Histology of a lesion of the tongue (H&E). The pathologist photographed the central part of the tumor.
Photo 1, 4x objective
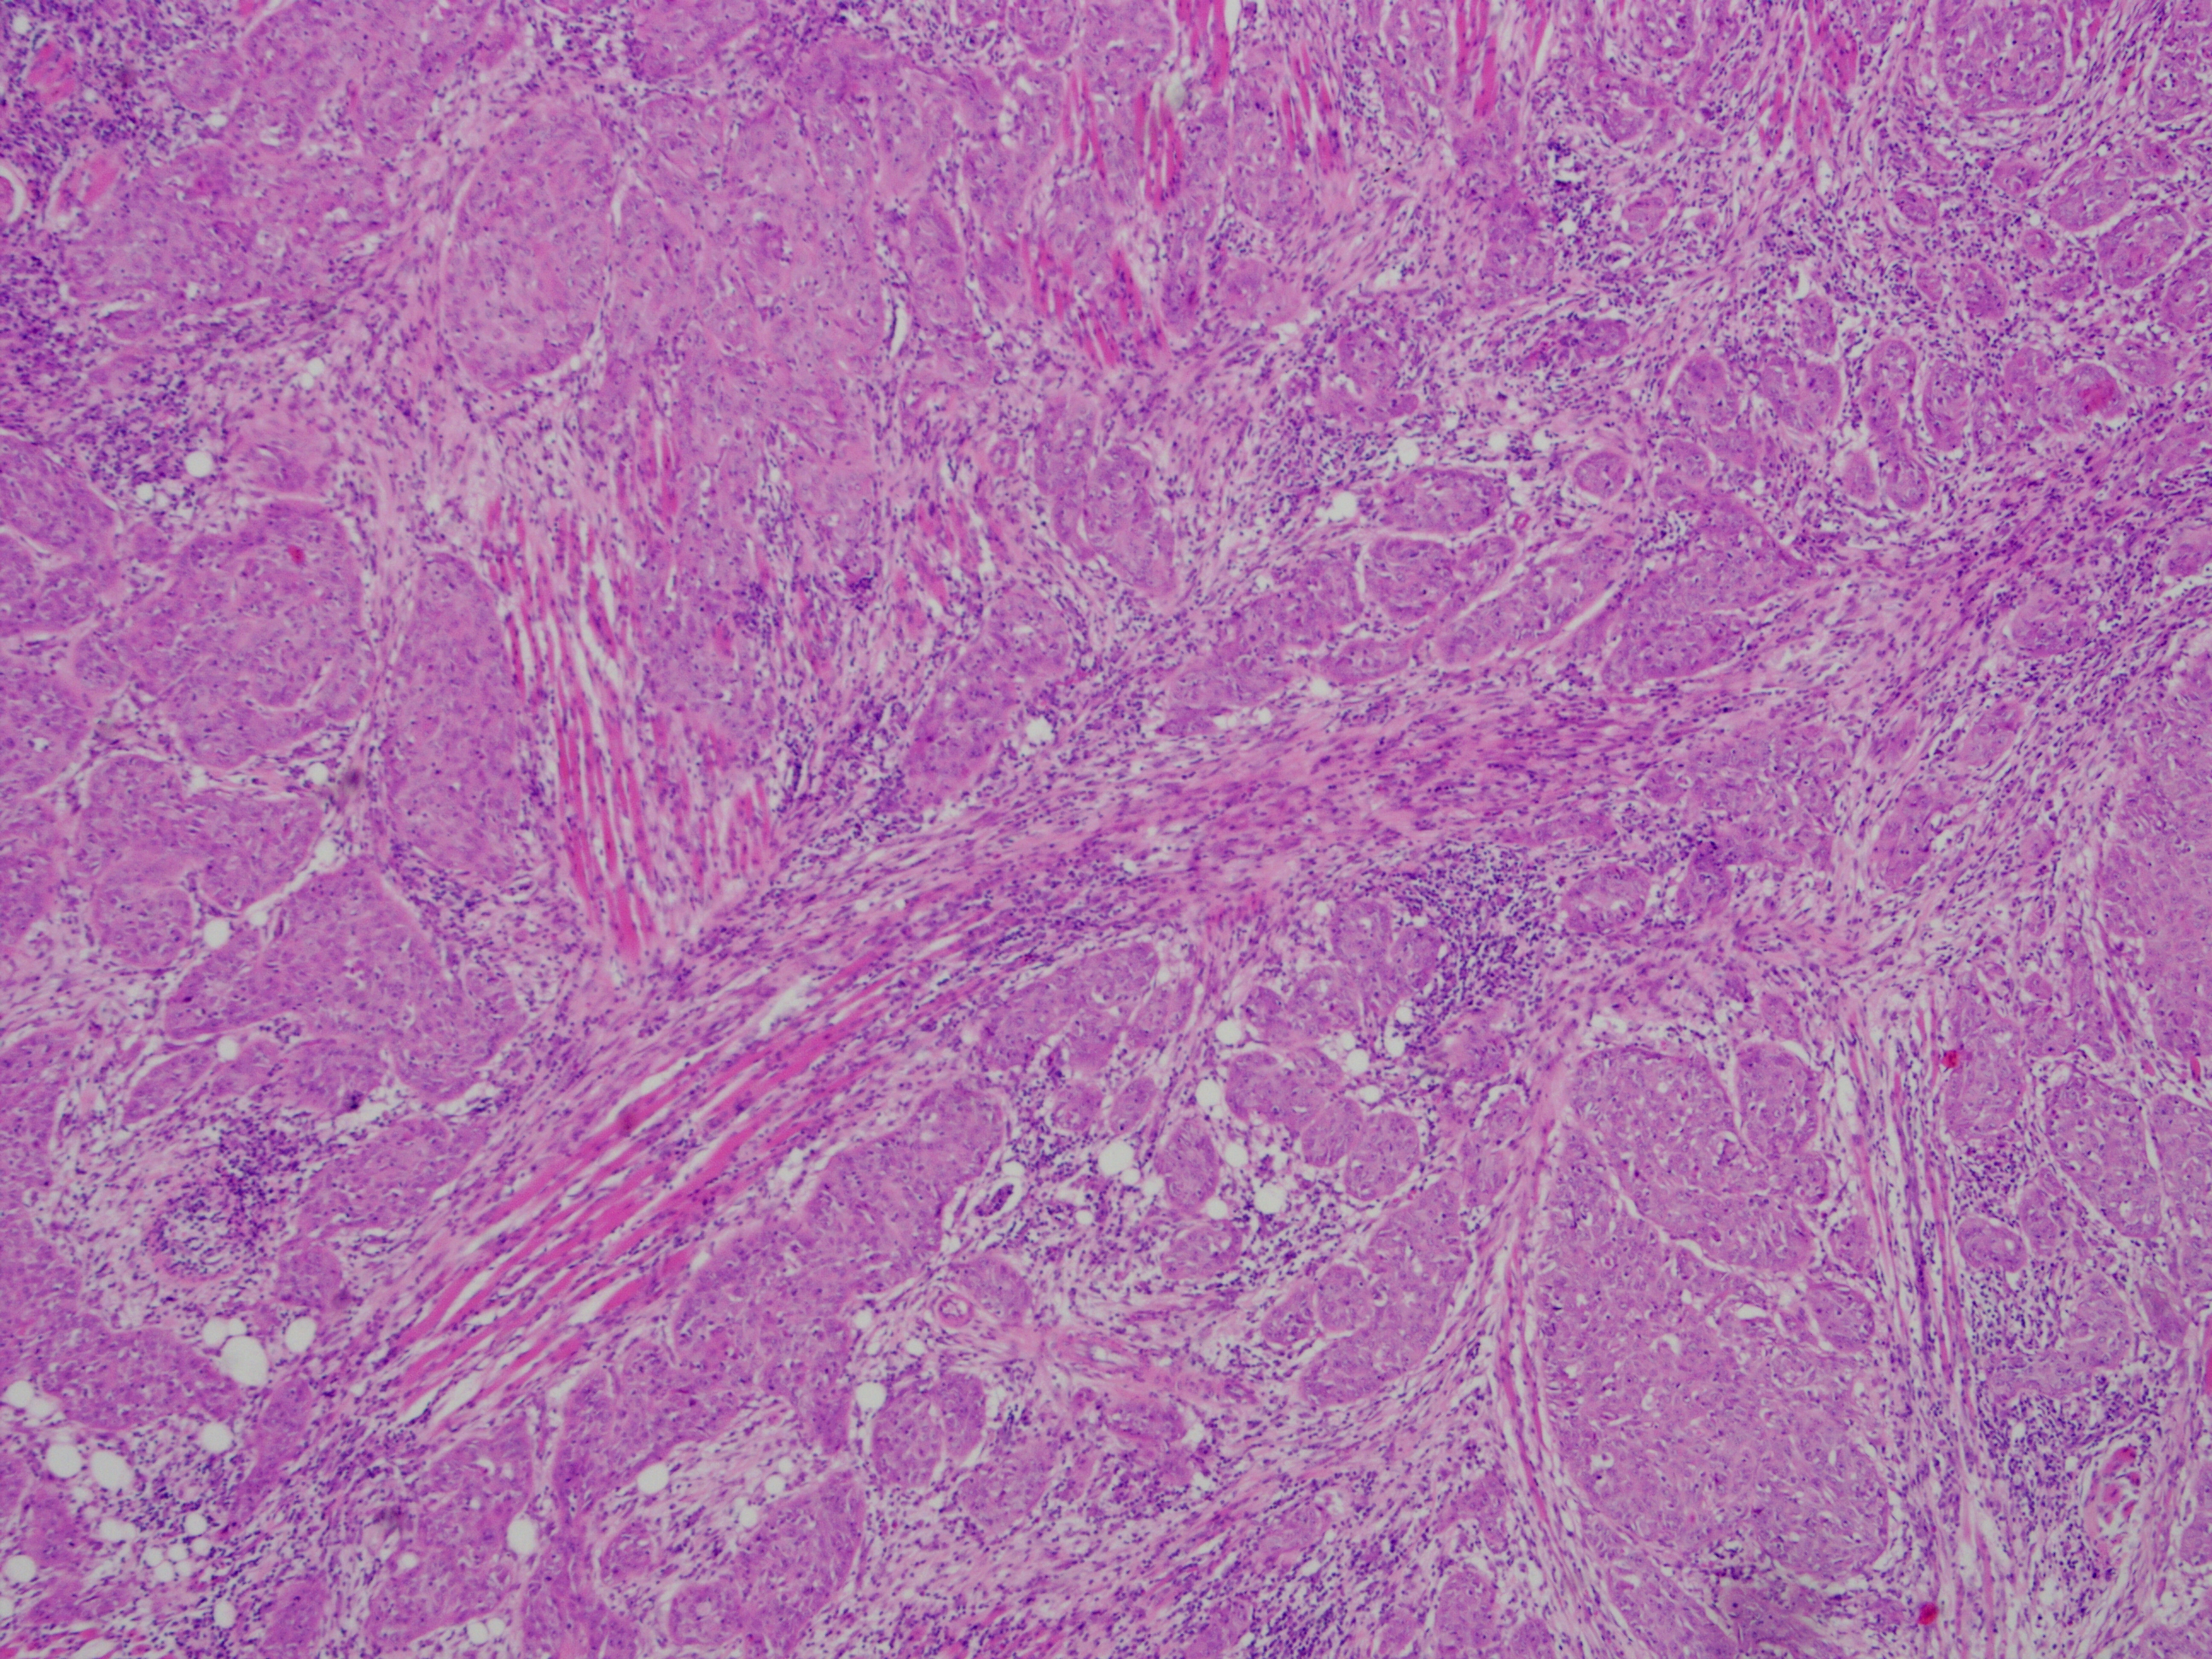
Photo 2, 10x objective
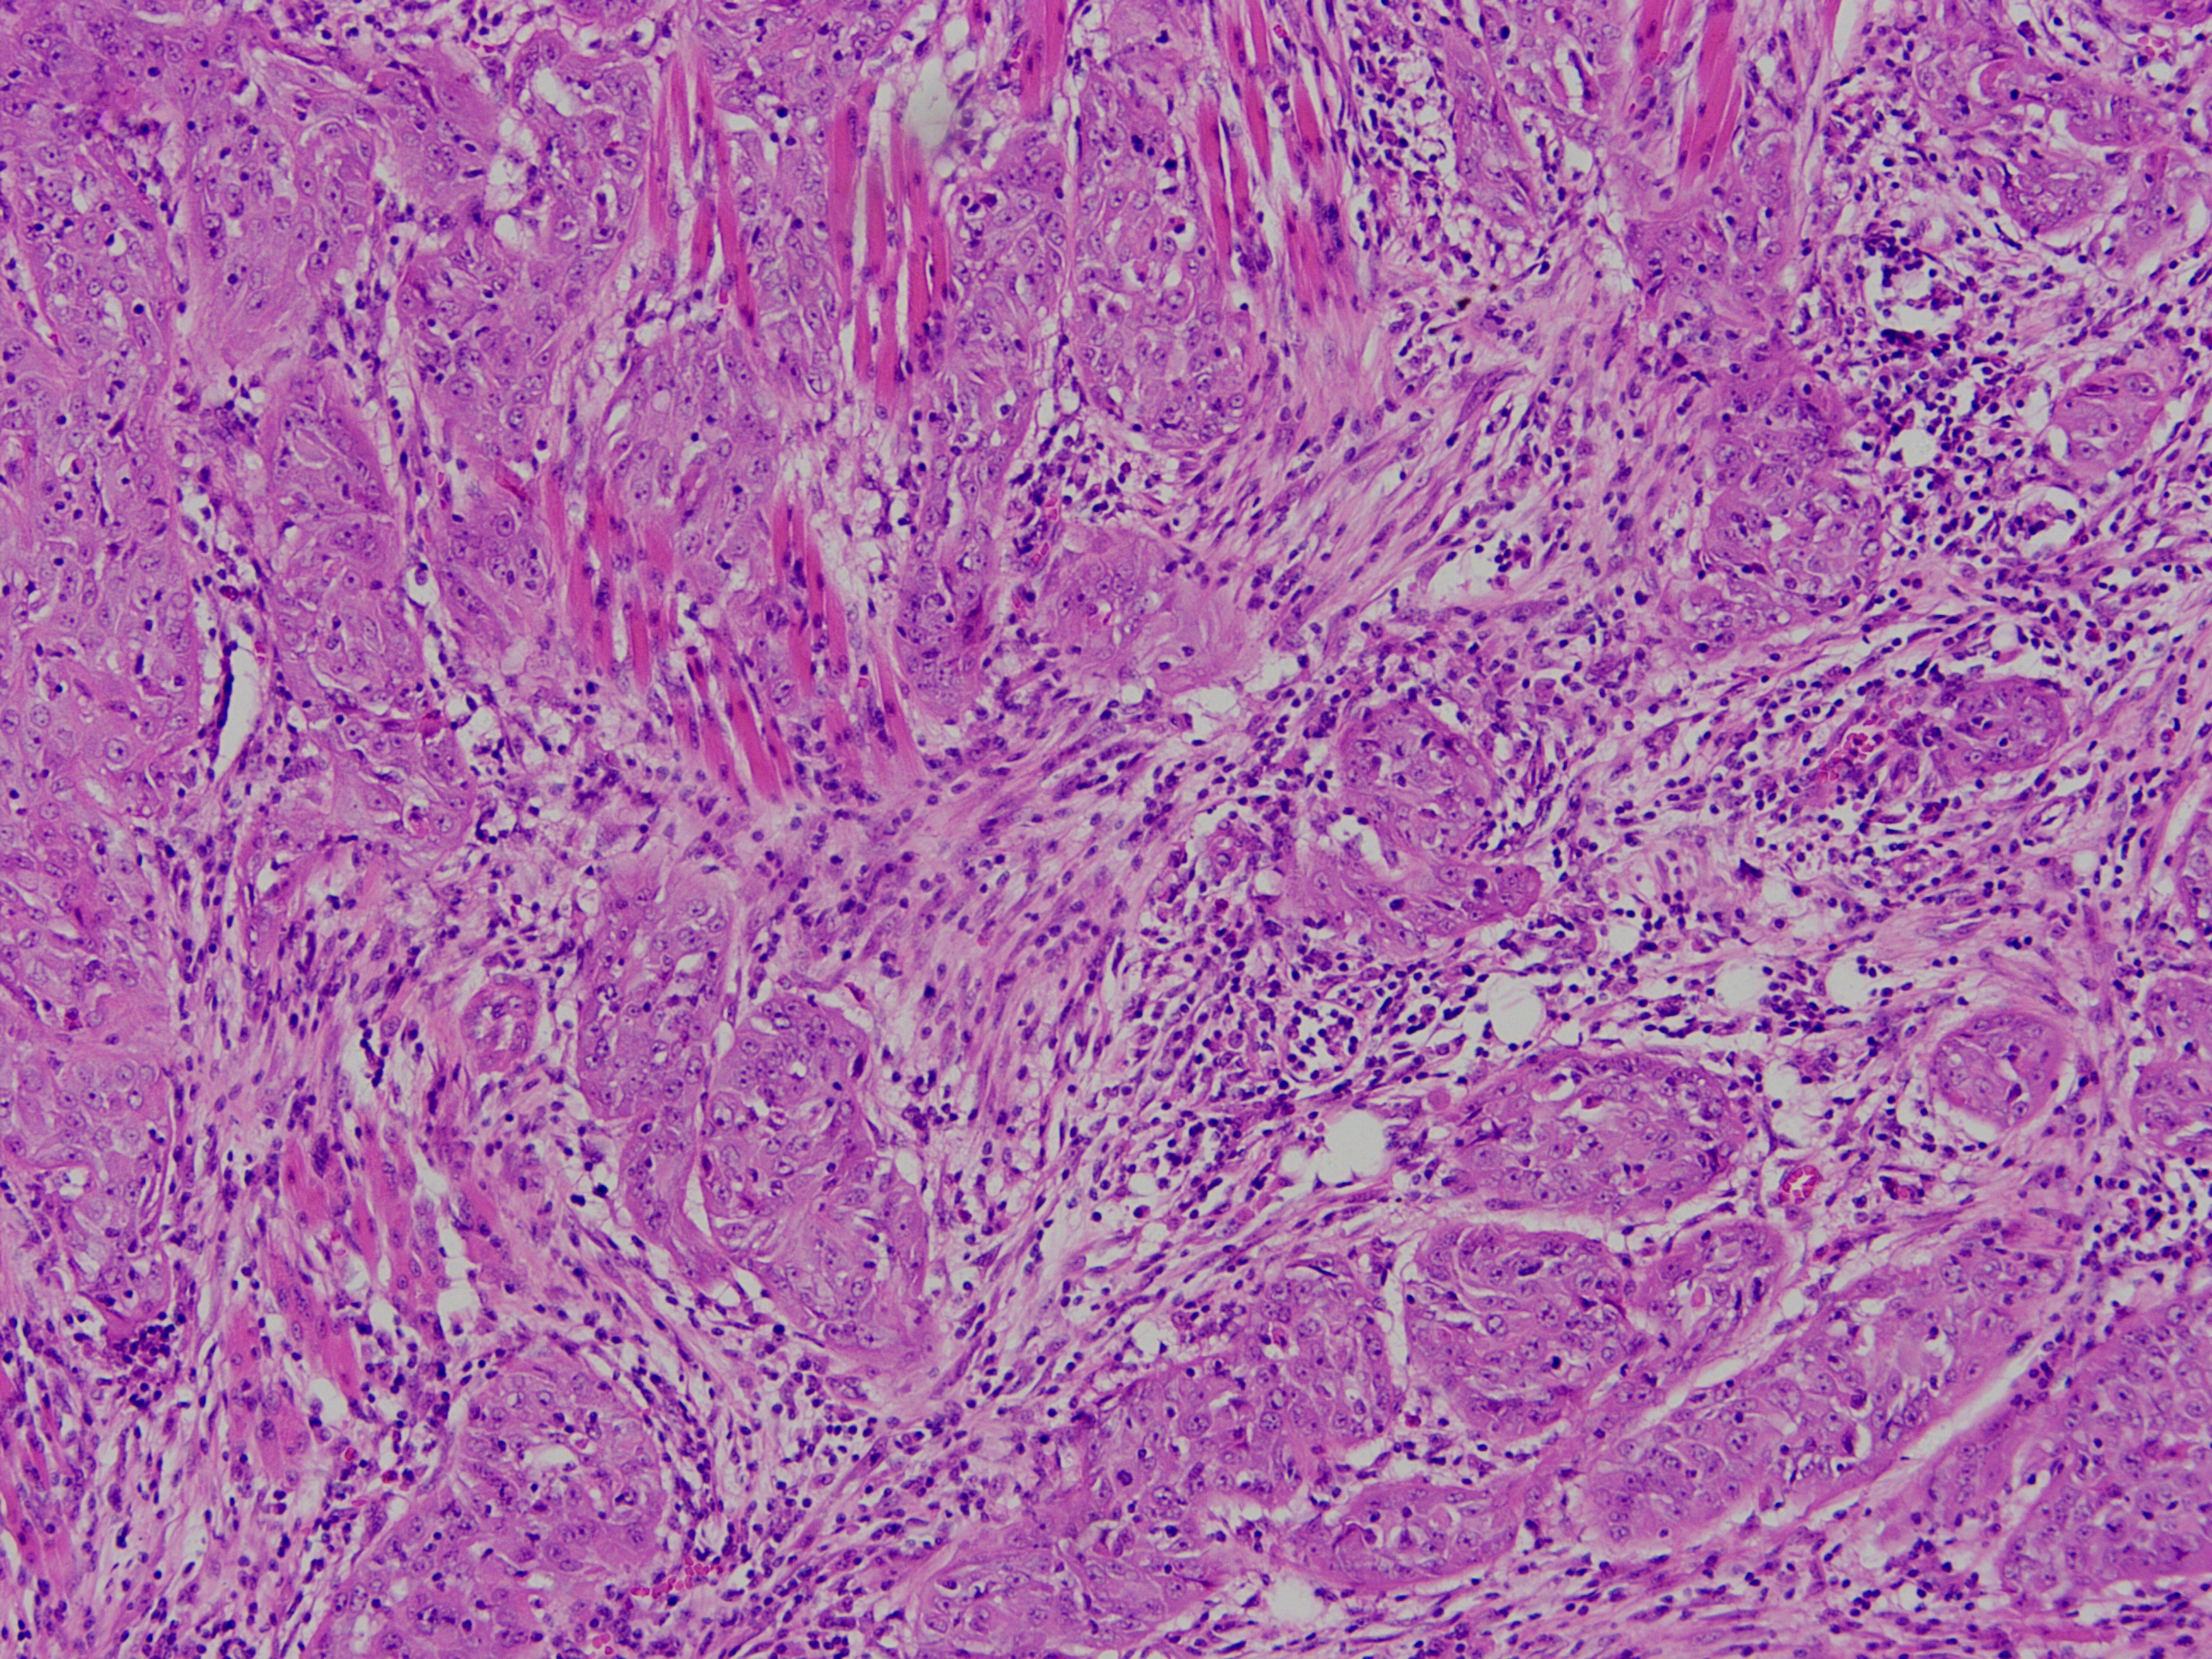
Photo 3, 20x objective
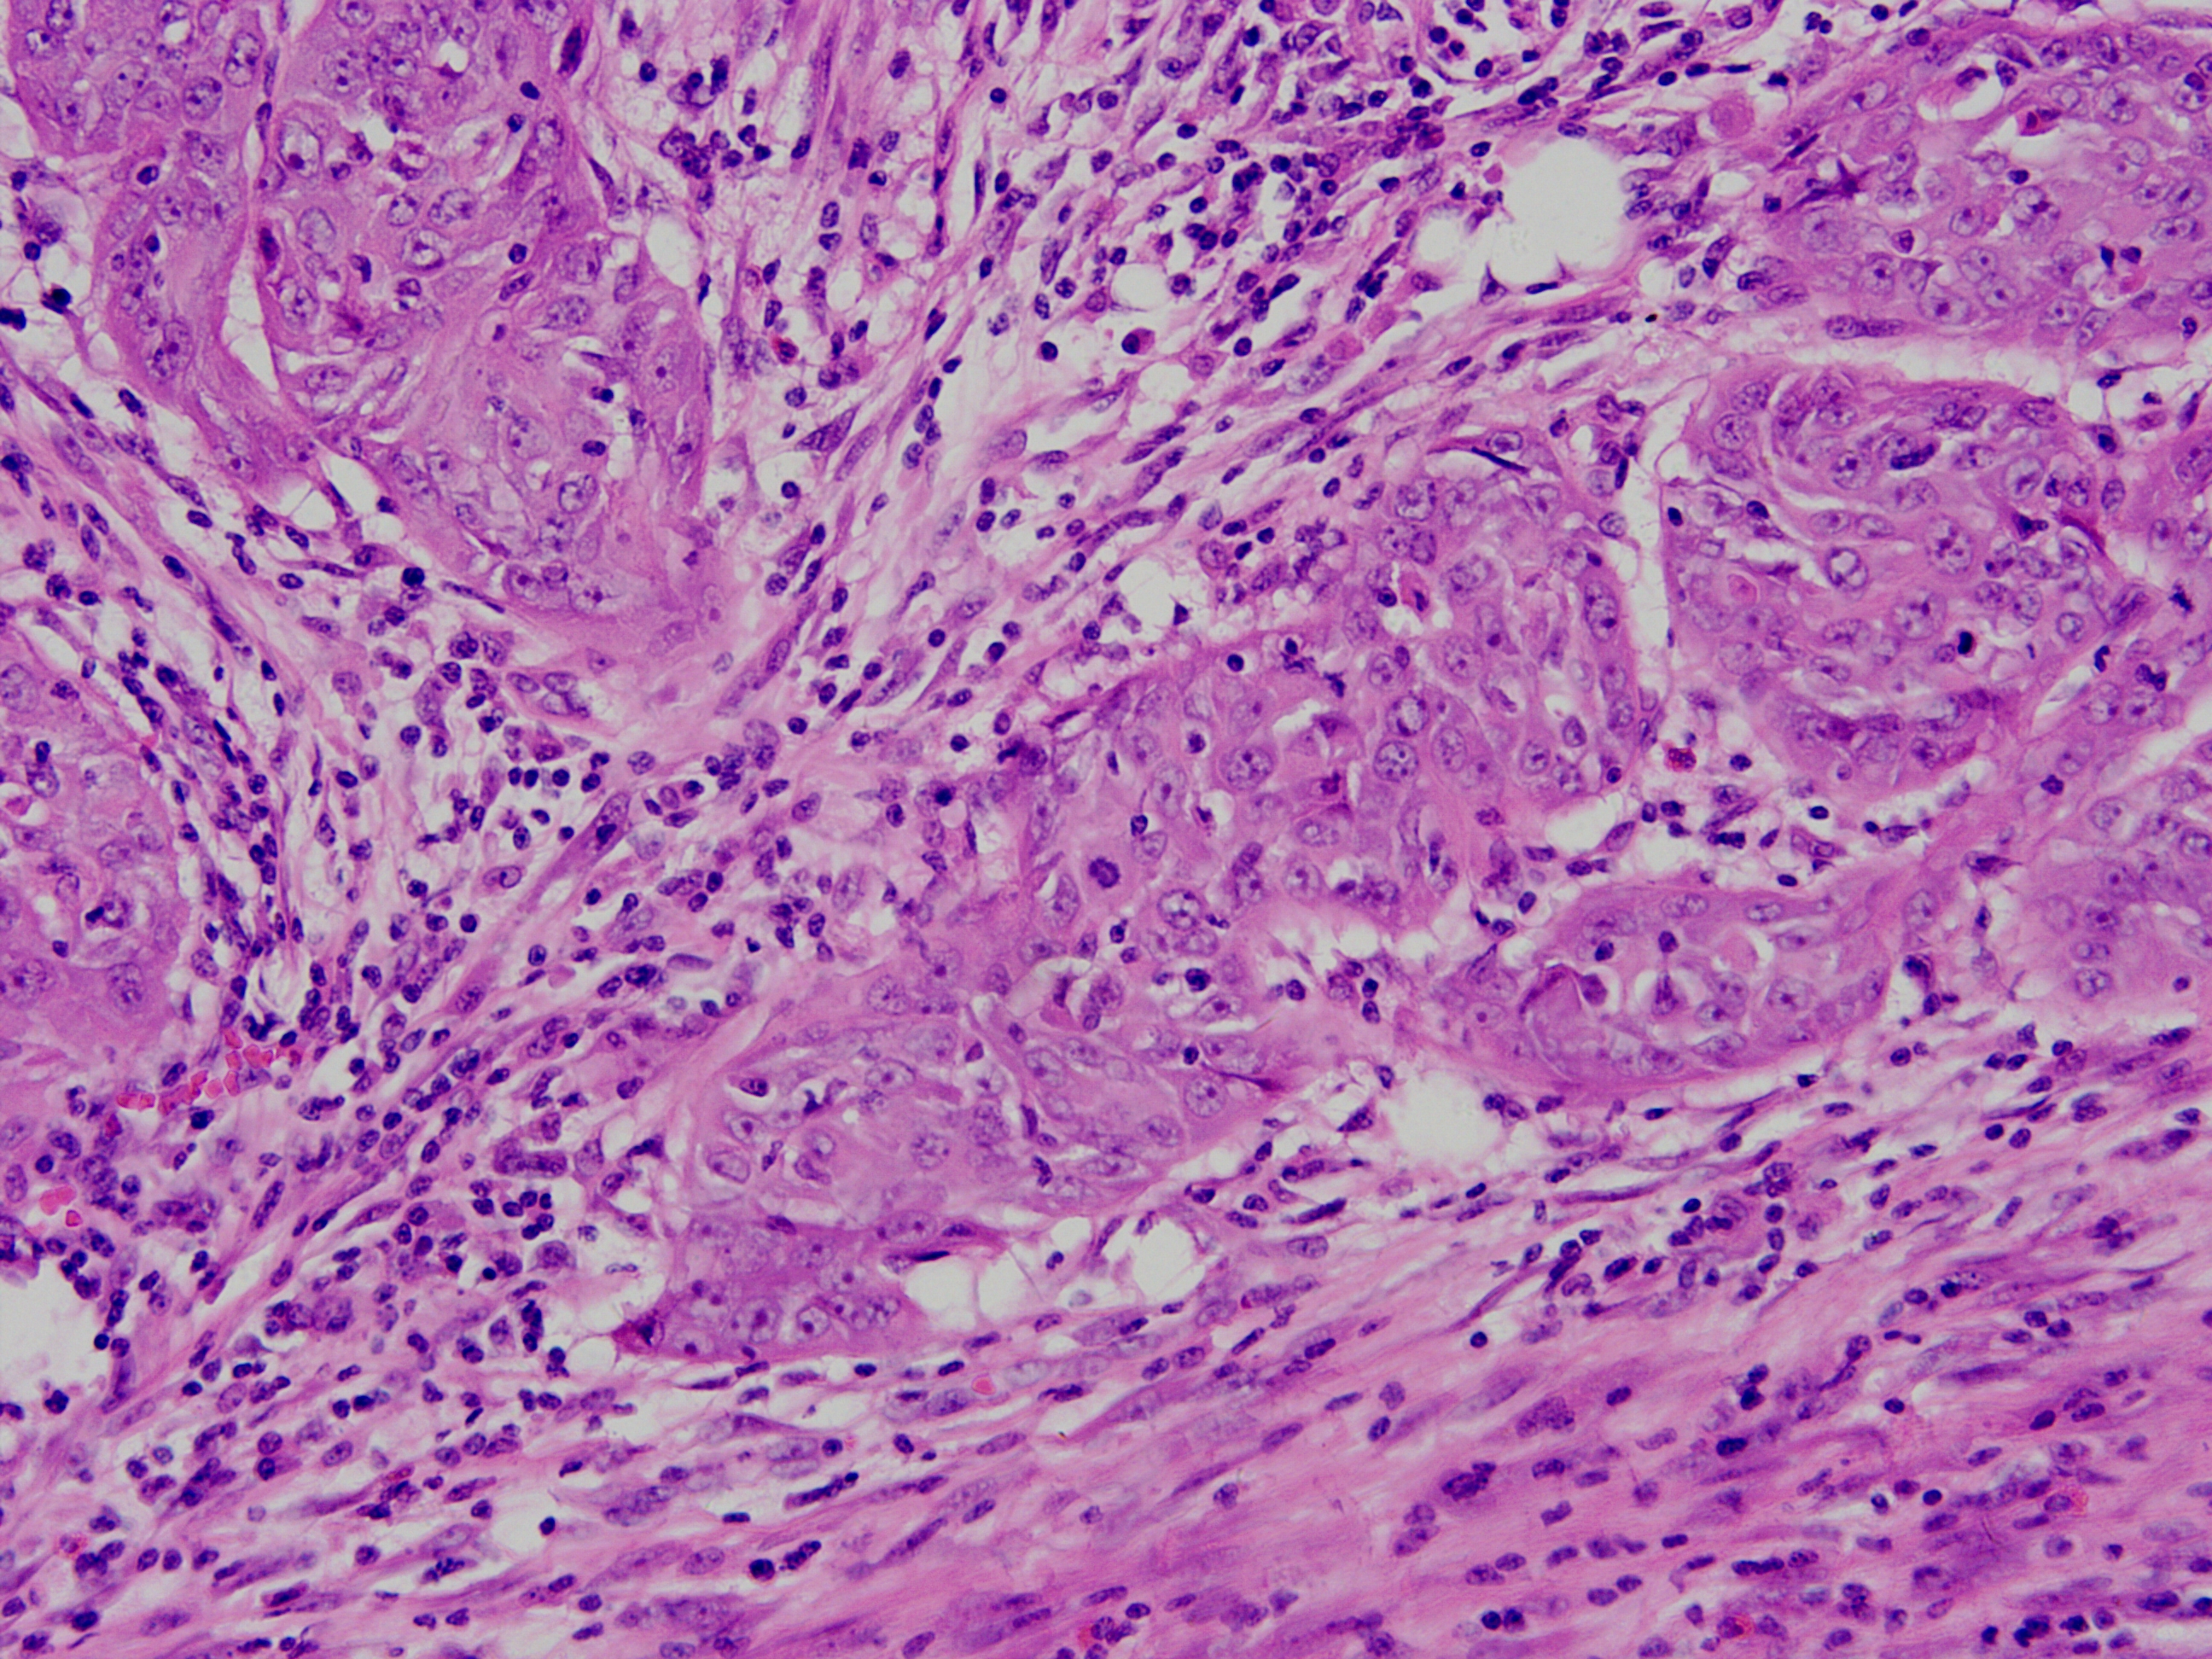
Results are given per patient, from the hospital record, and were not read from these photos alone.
Diagnosis: oral squamous cell carcinoma
Histologic grade: moderately differentiated
Vascular invasion: not recorded
Perineural invasion: recorded
Metastasis to head and neck lymph nodes: recorded
Surgical margin: clear of tumor